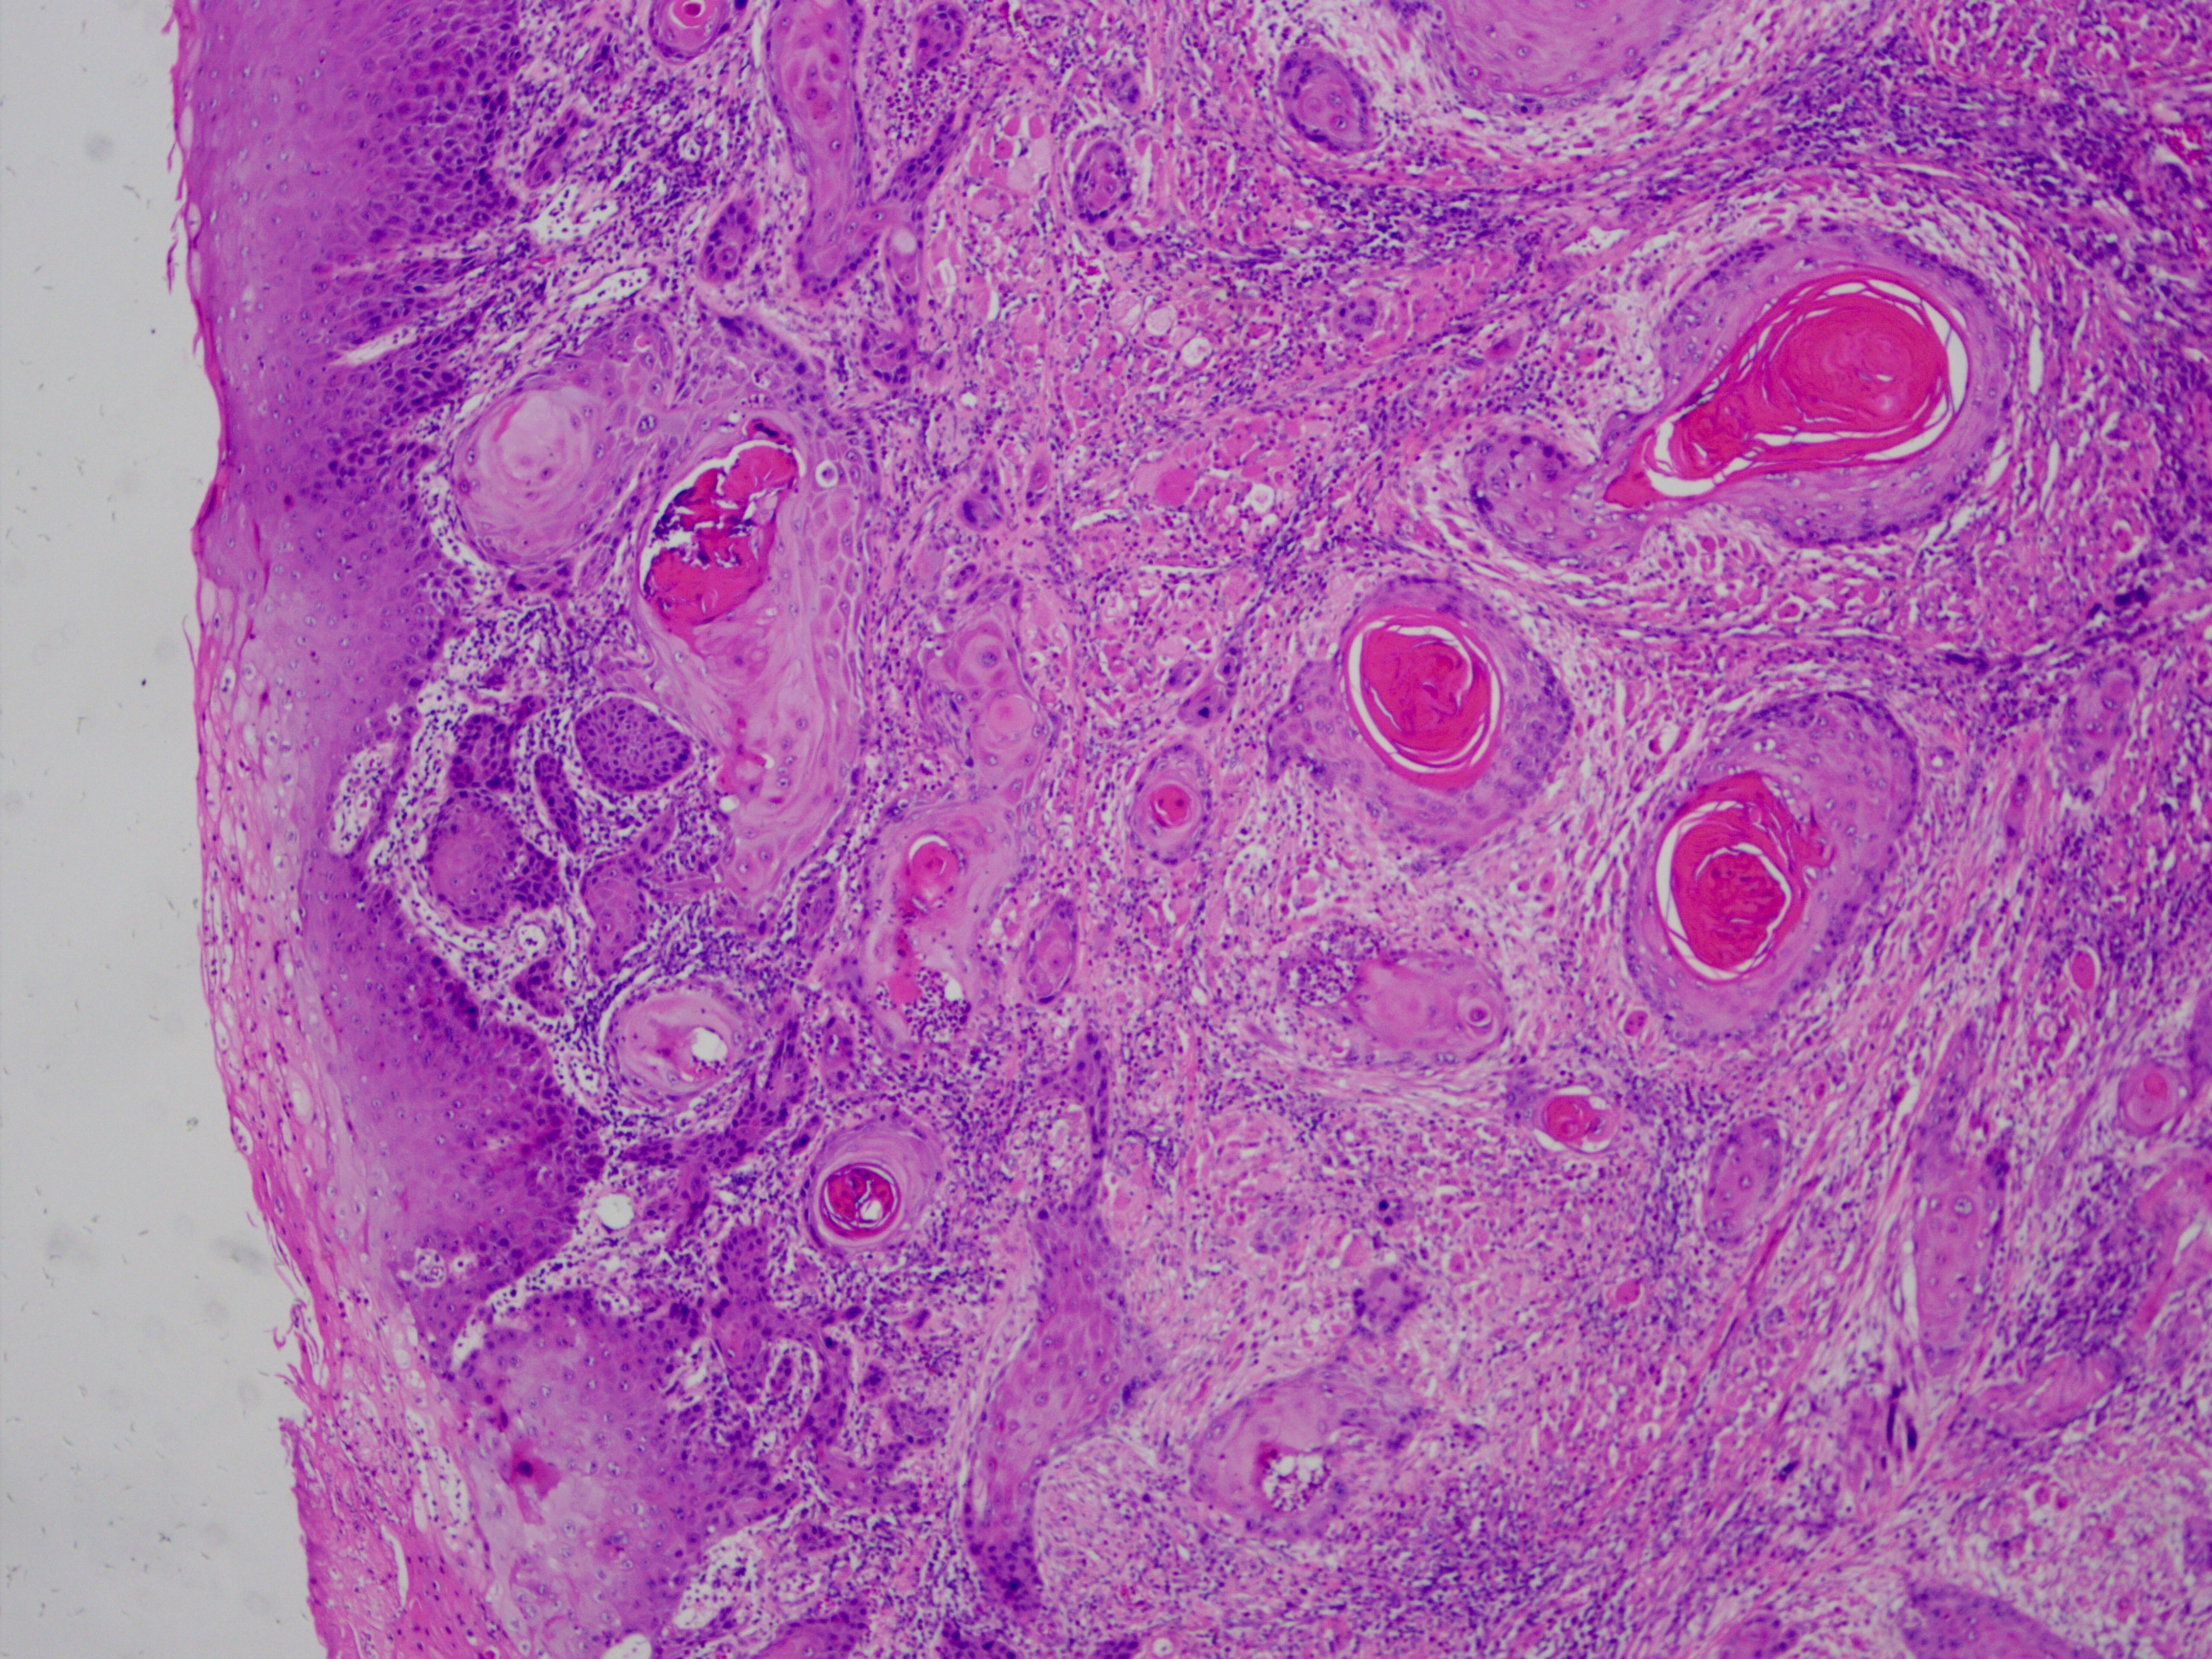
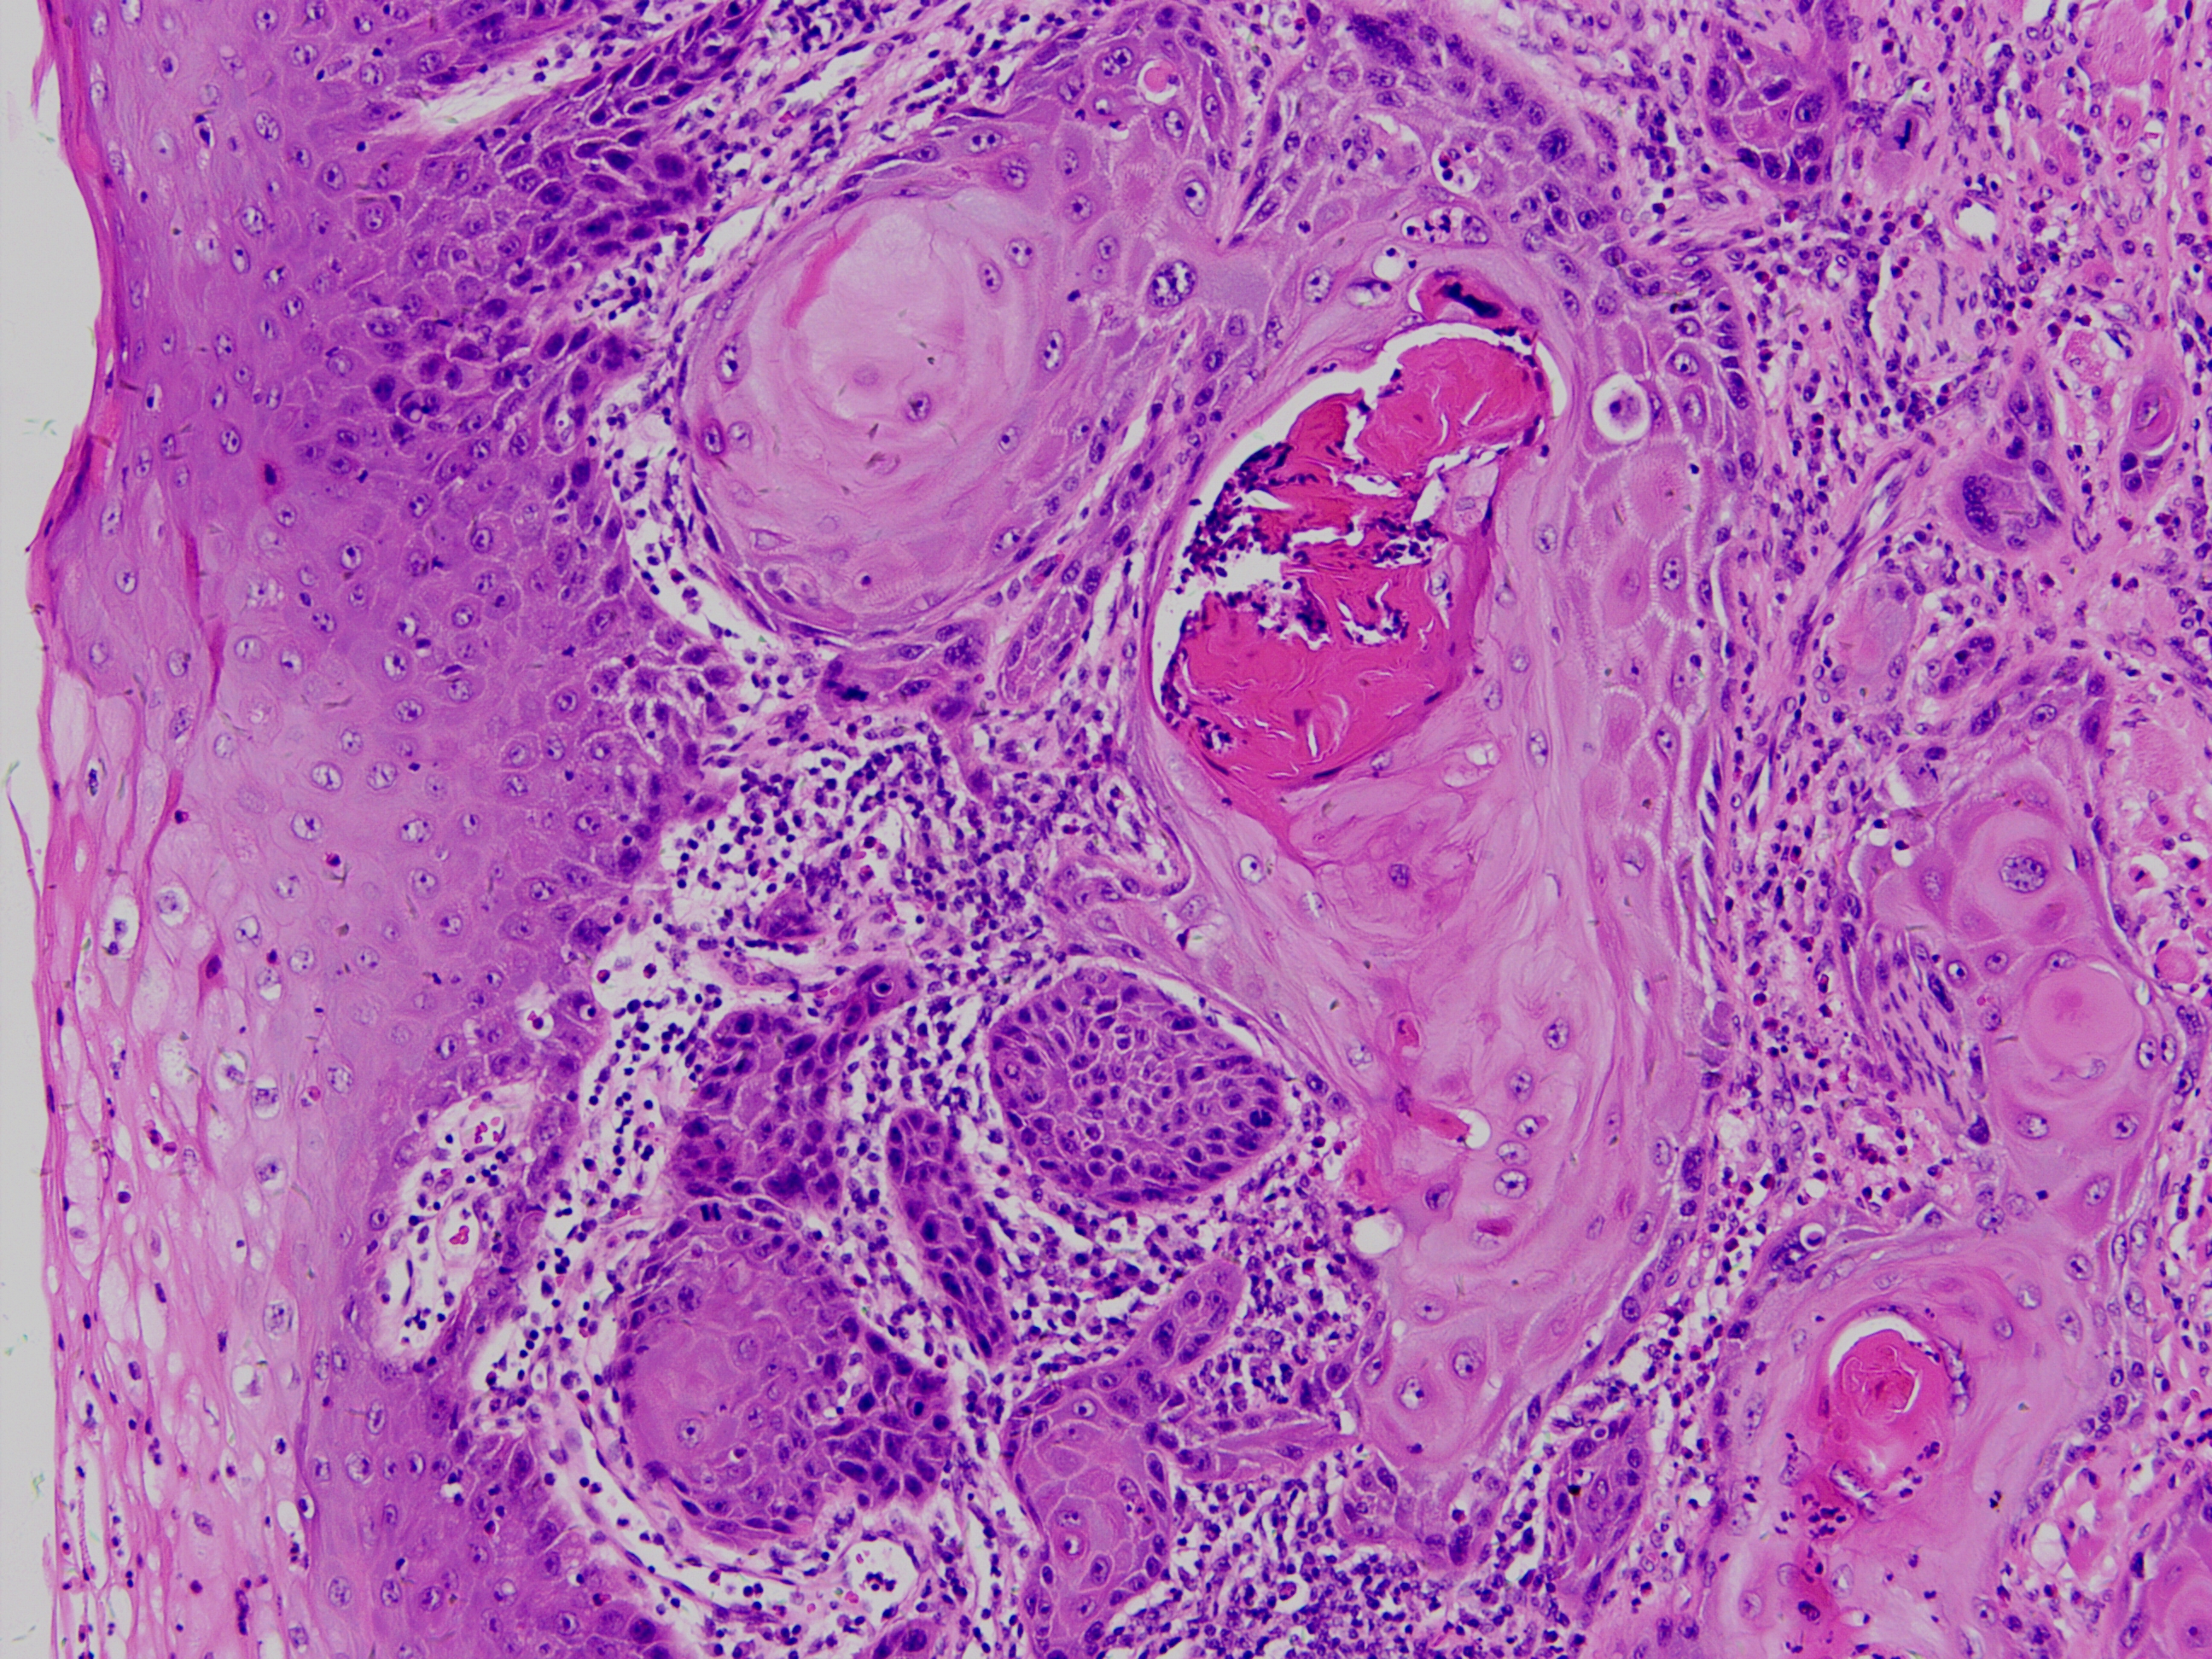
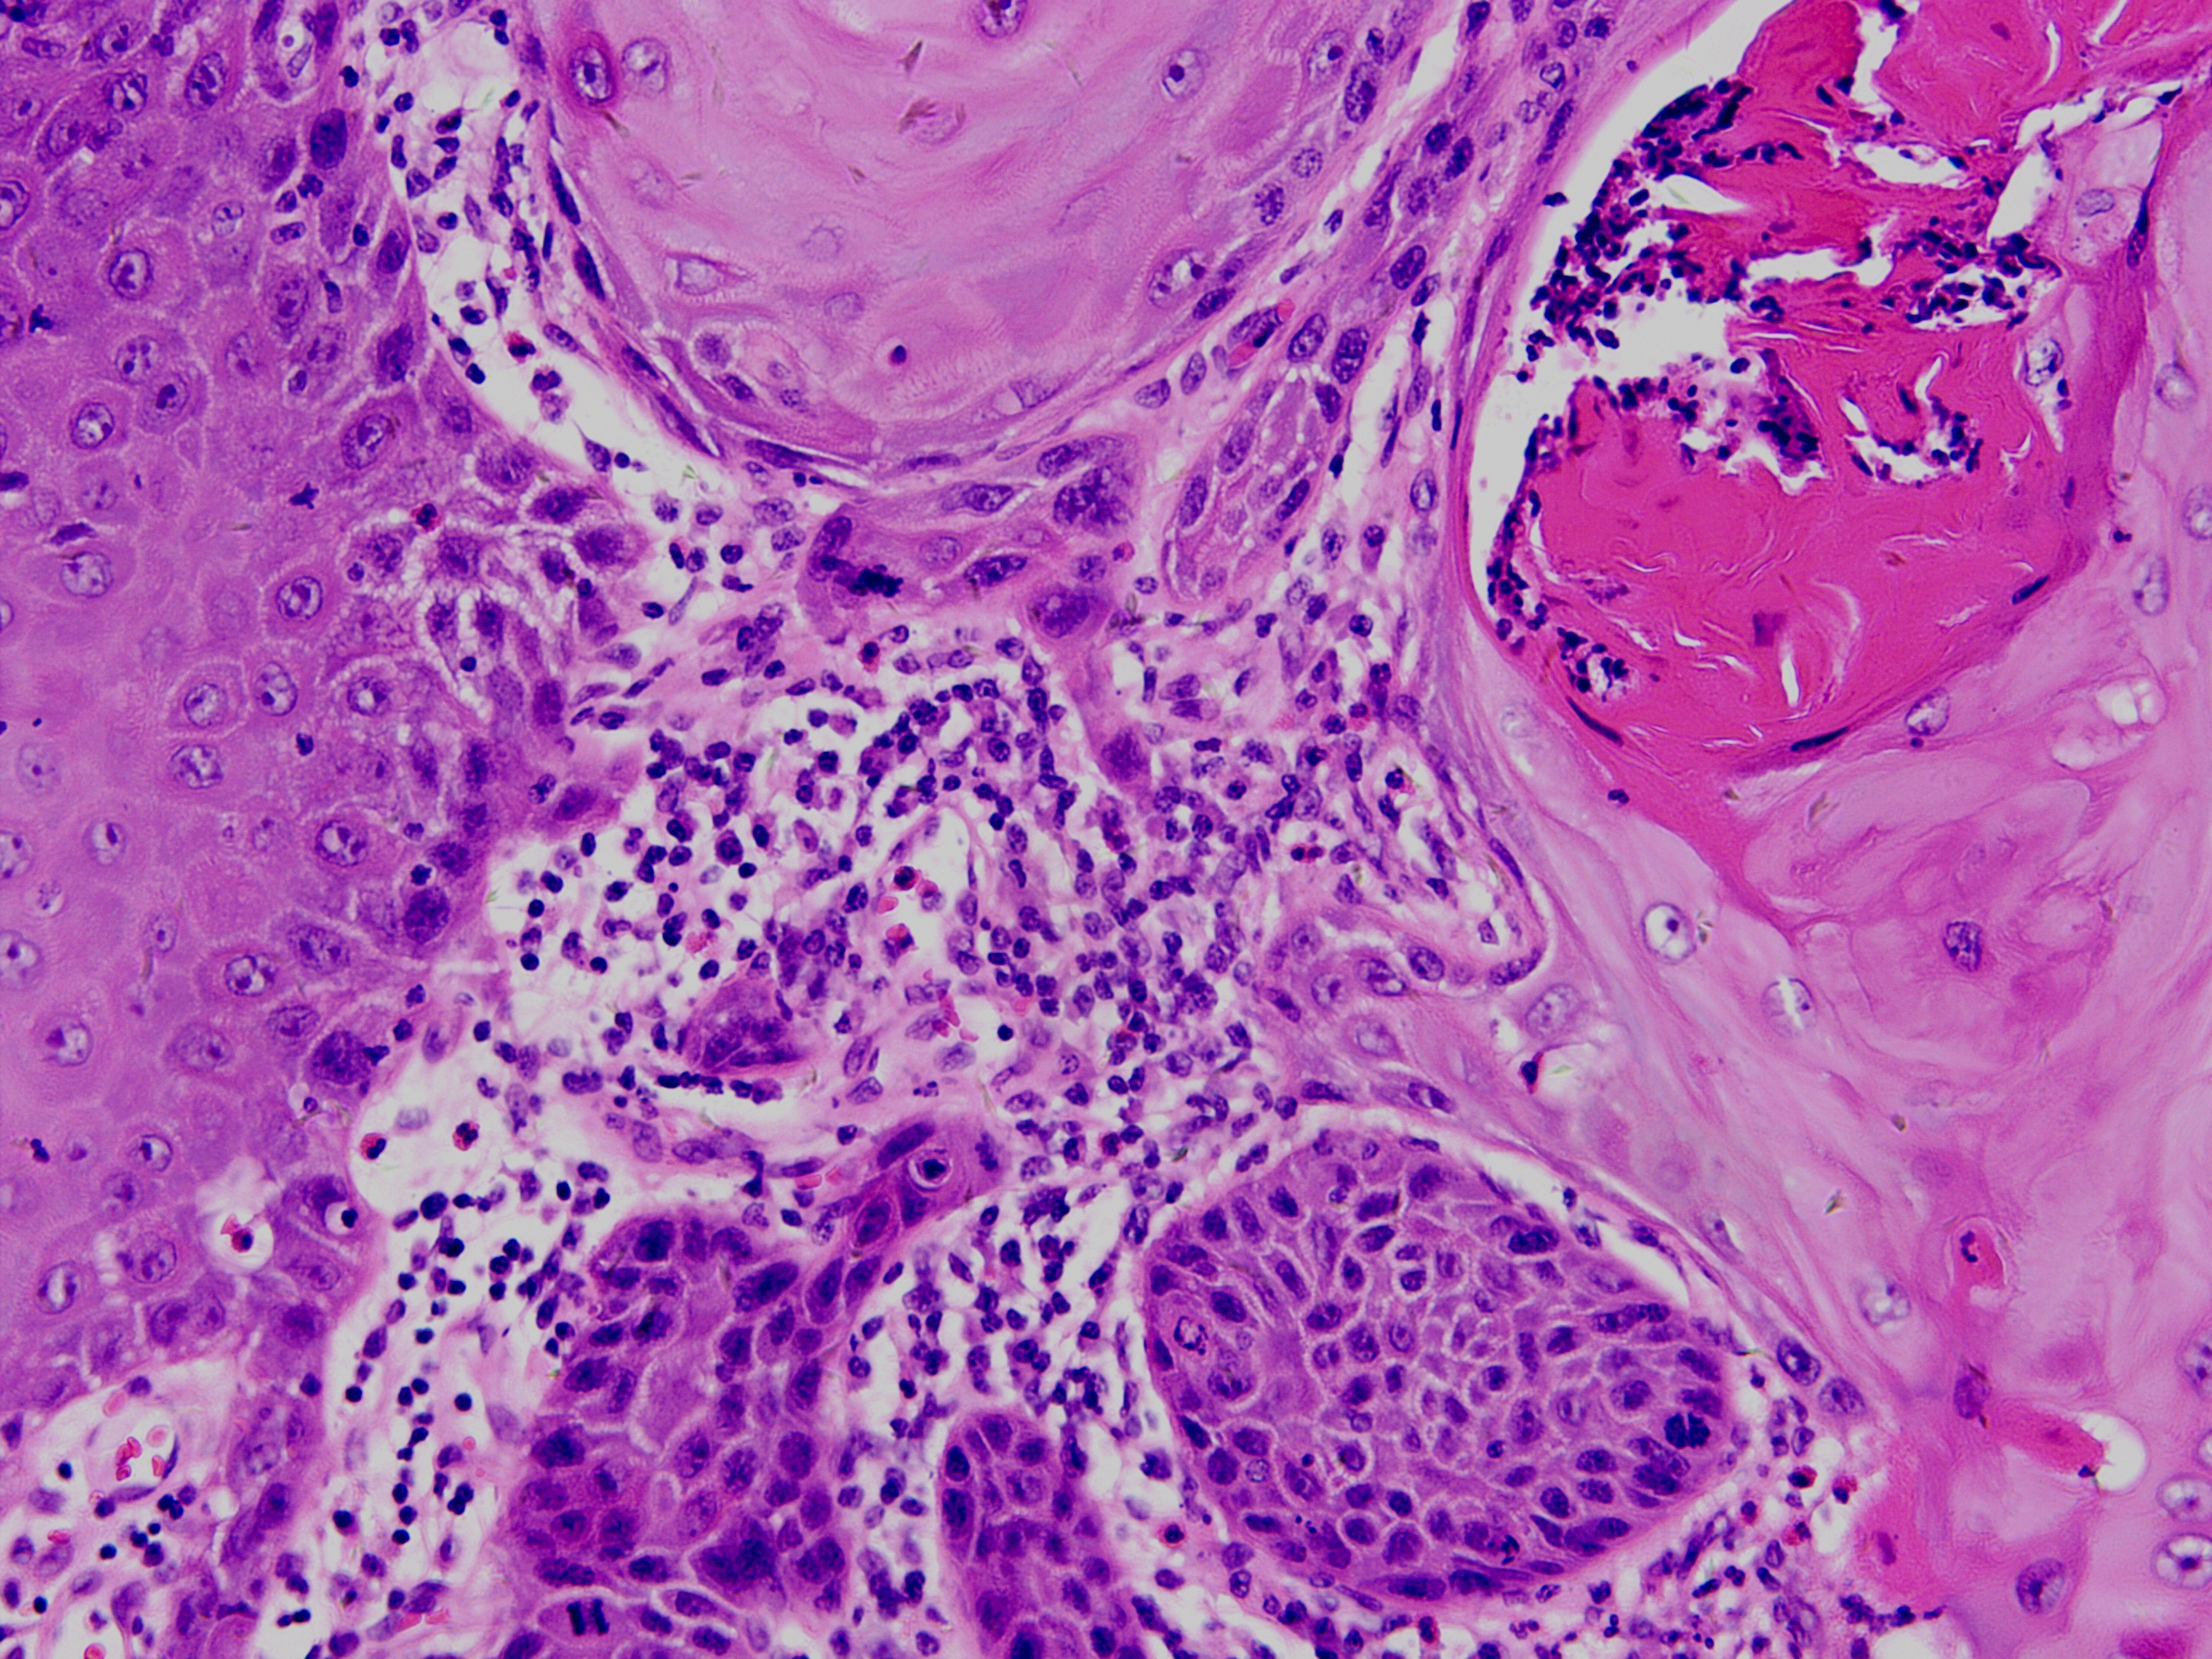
Hematoxylin and eosin section from the tongue, with the lesion photographed through the microscope at ×40, ×100 and ×200, in that order.
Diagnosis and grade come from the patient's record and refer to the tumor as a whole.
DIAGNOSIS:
Squamous cell carcinoma (SCC), well differentiated.